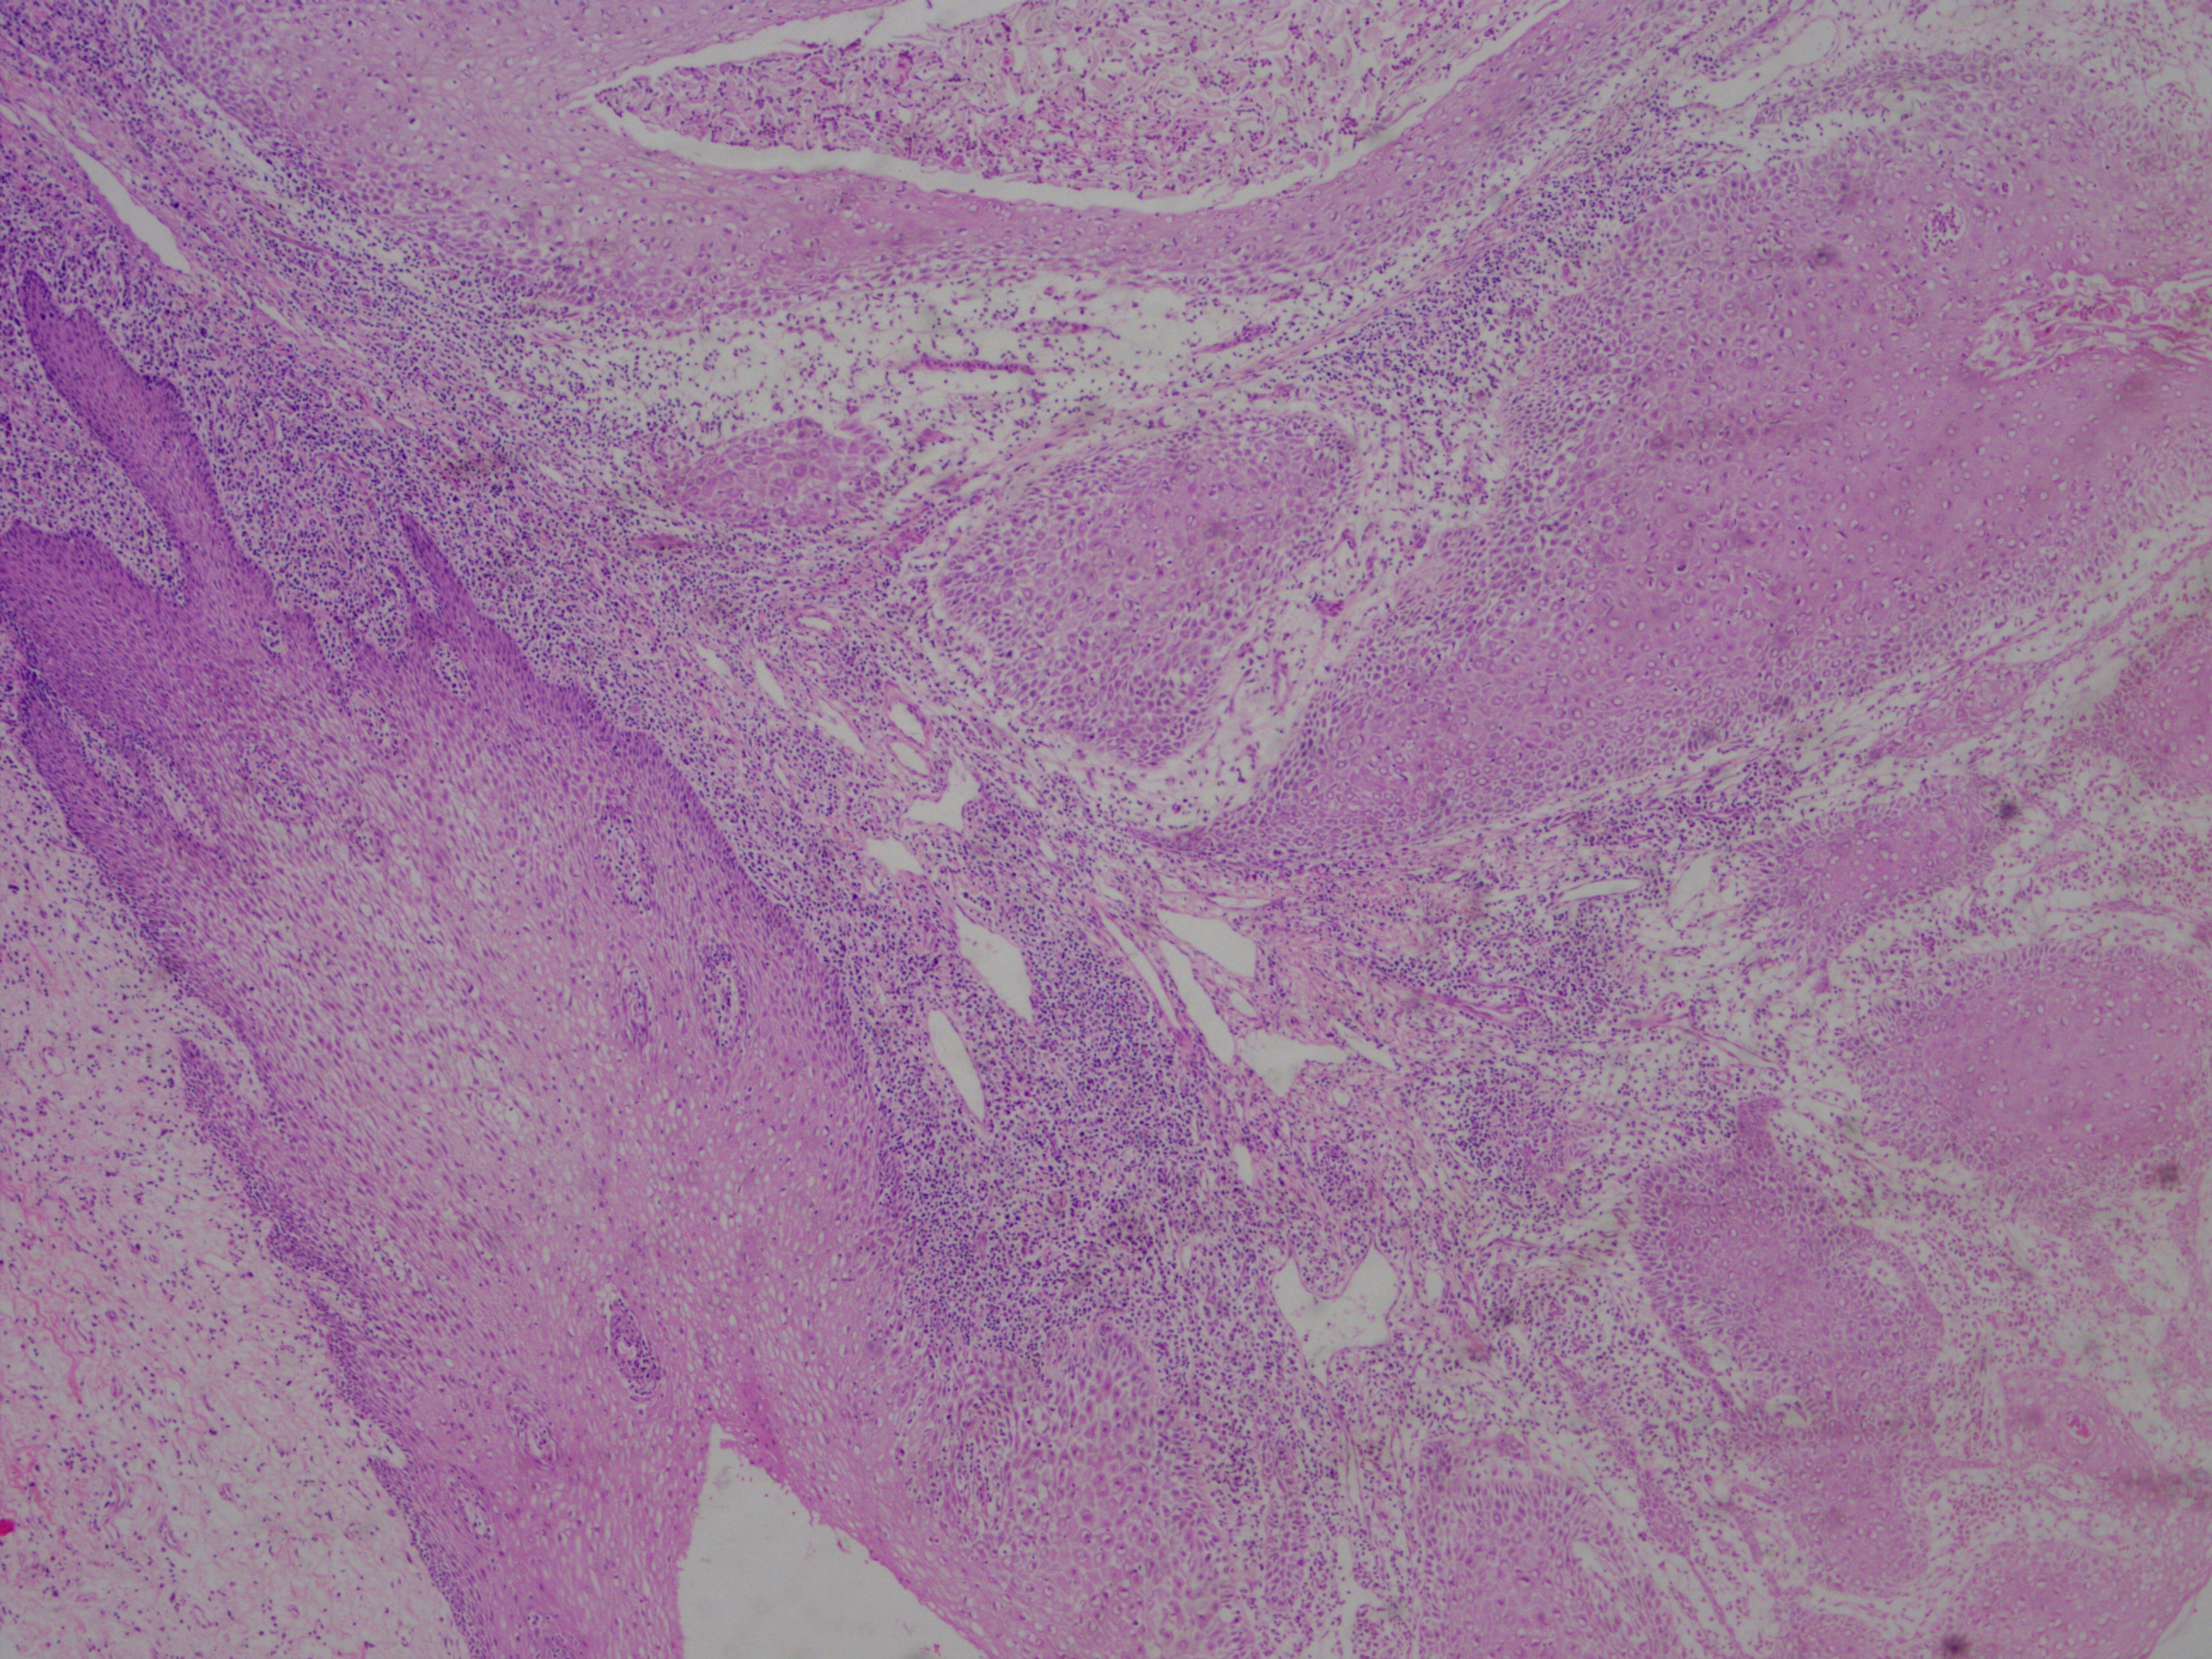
Image 1: H&E stain, 4× objective.
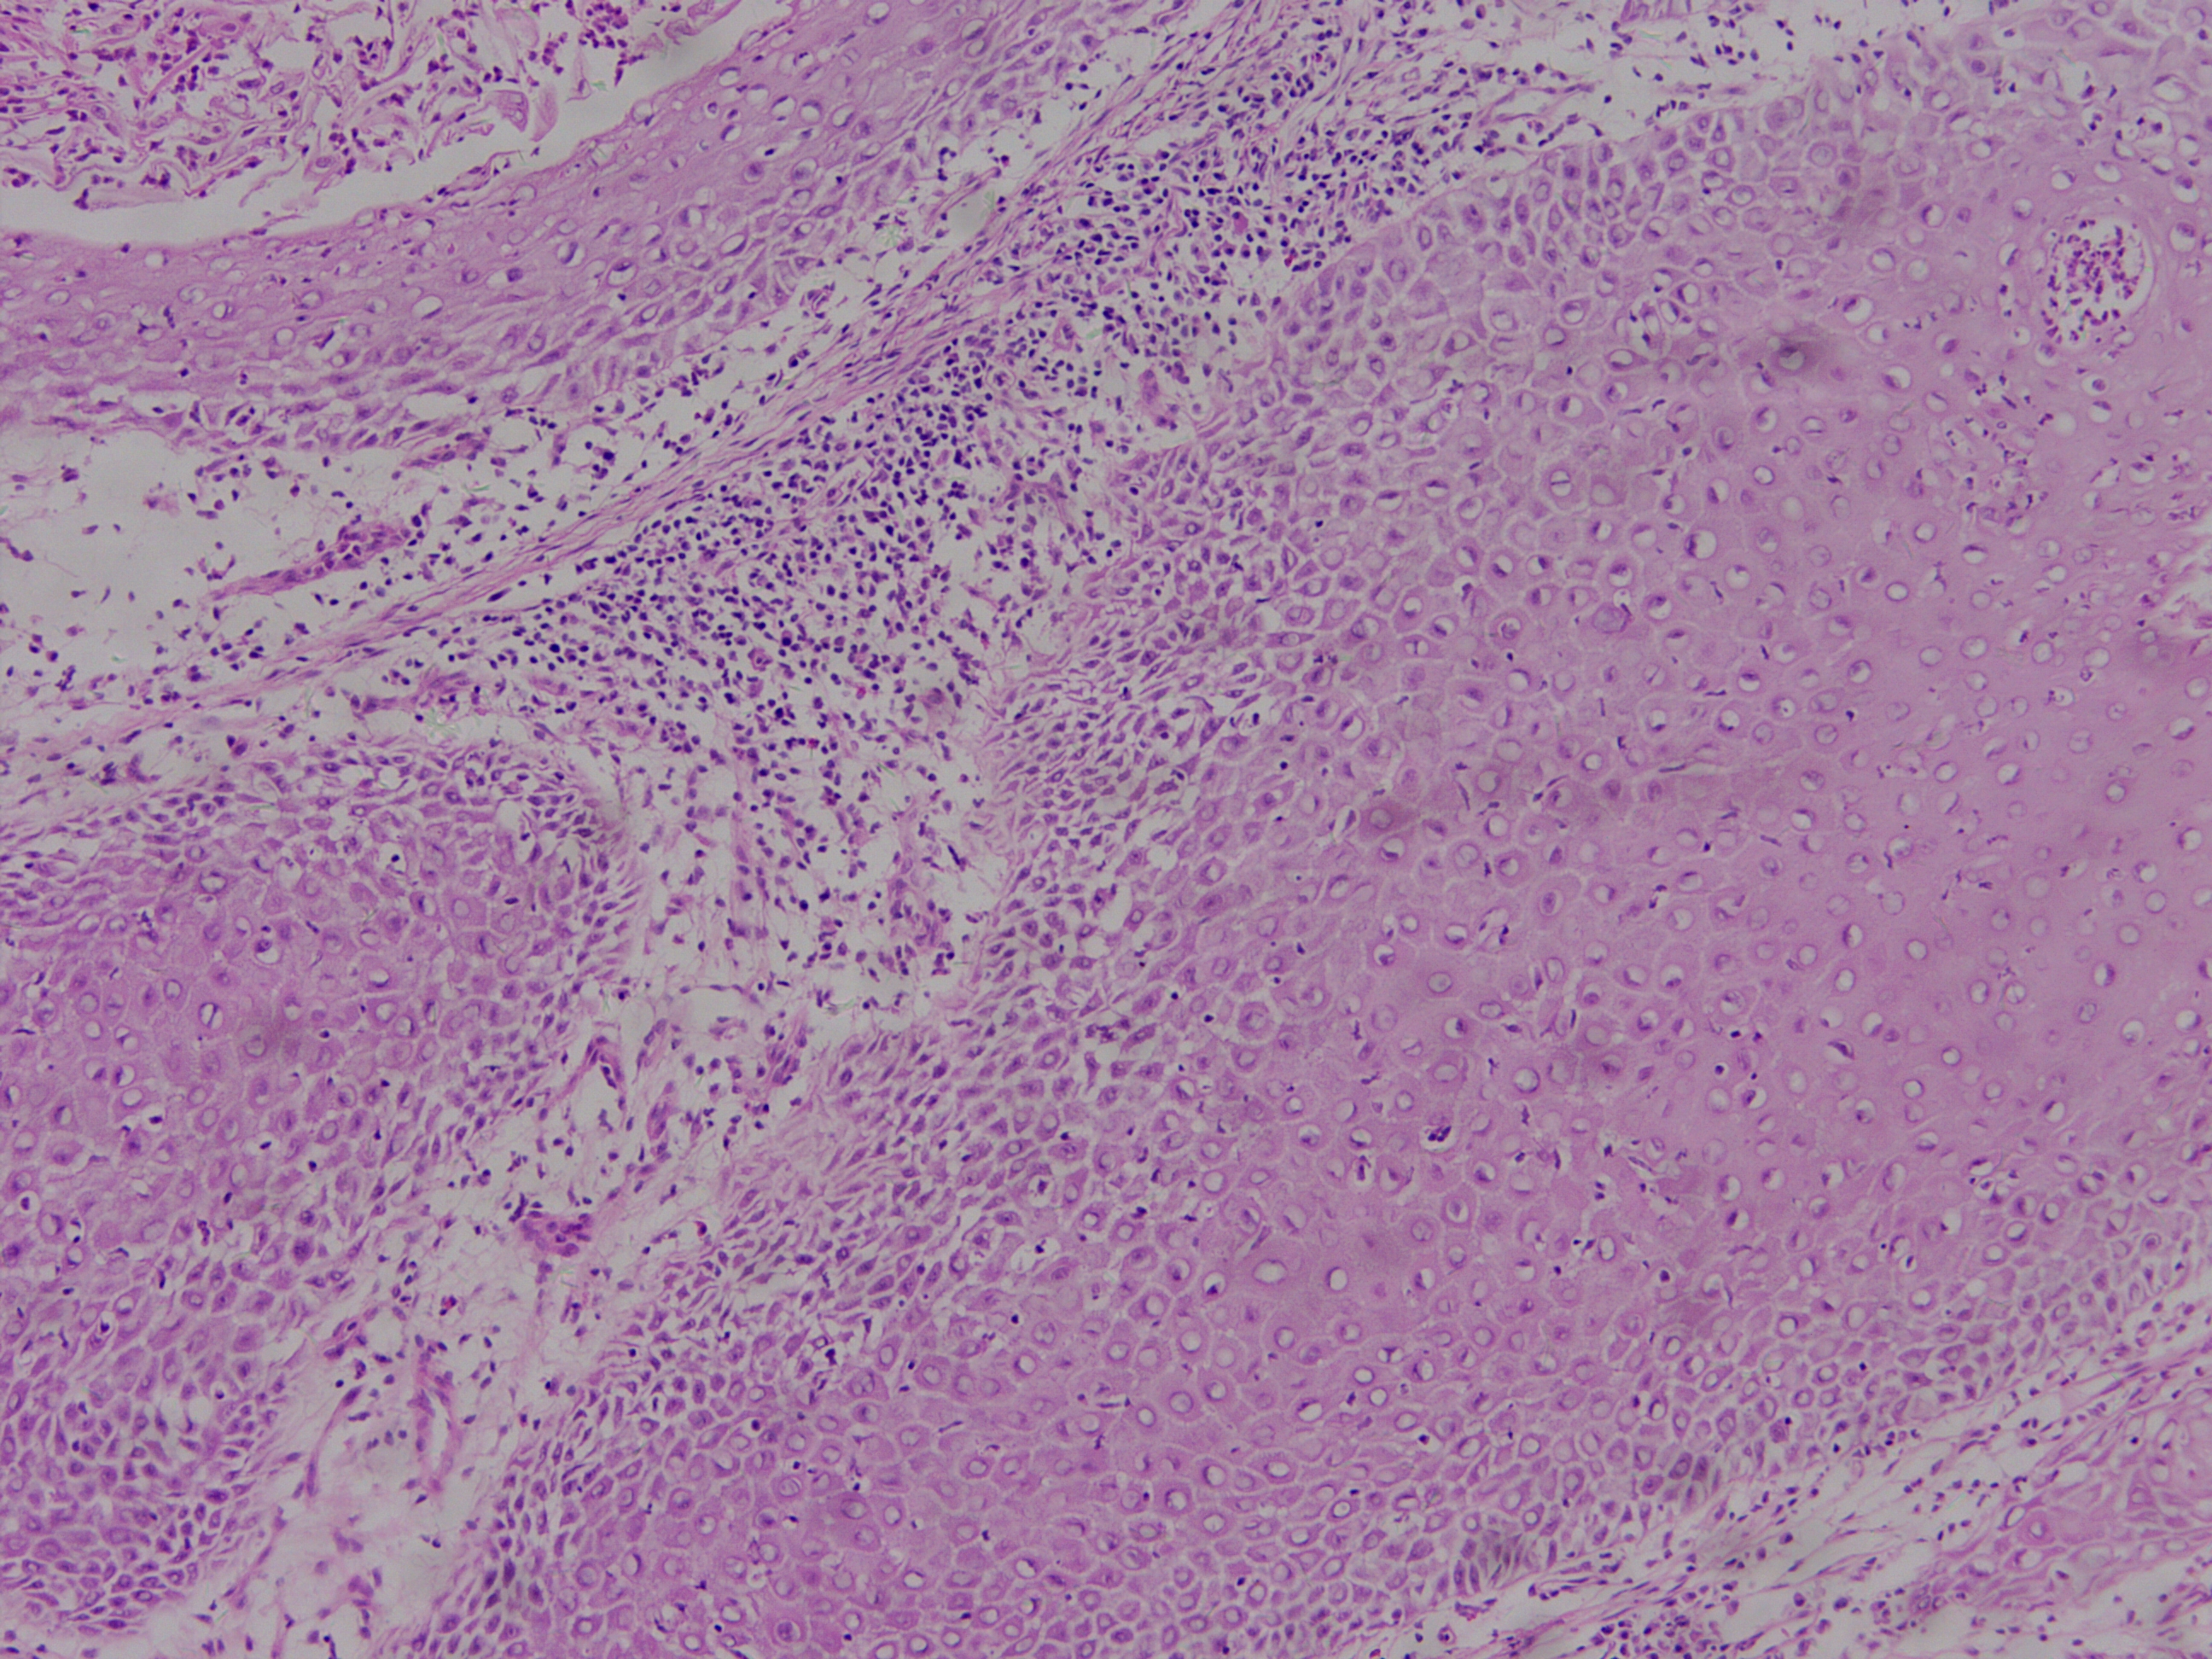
Image 2: H&E stain, 10× objective.
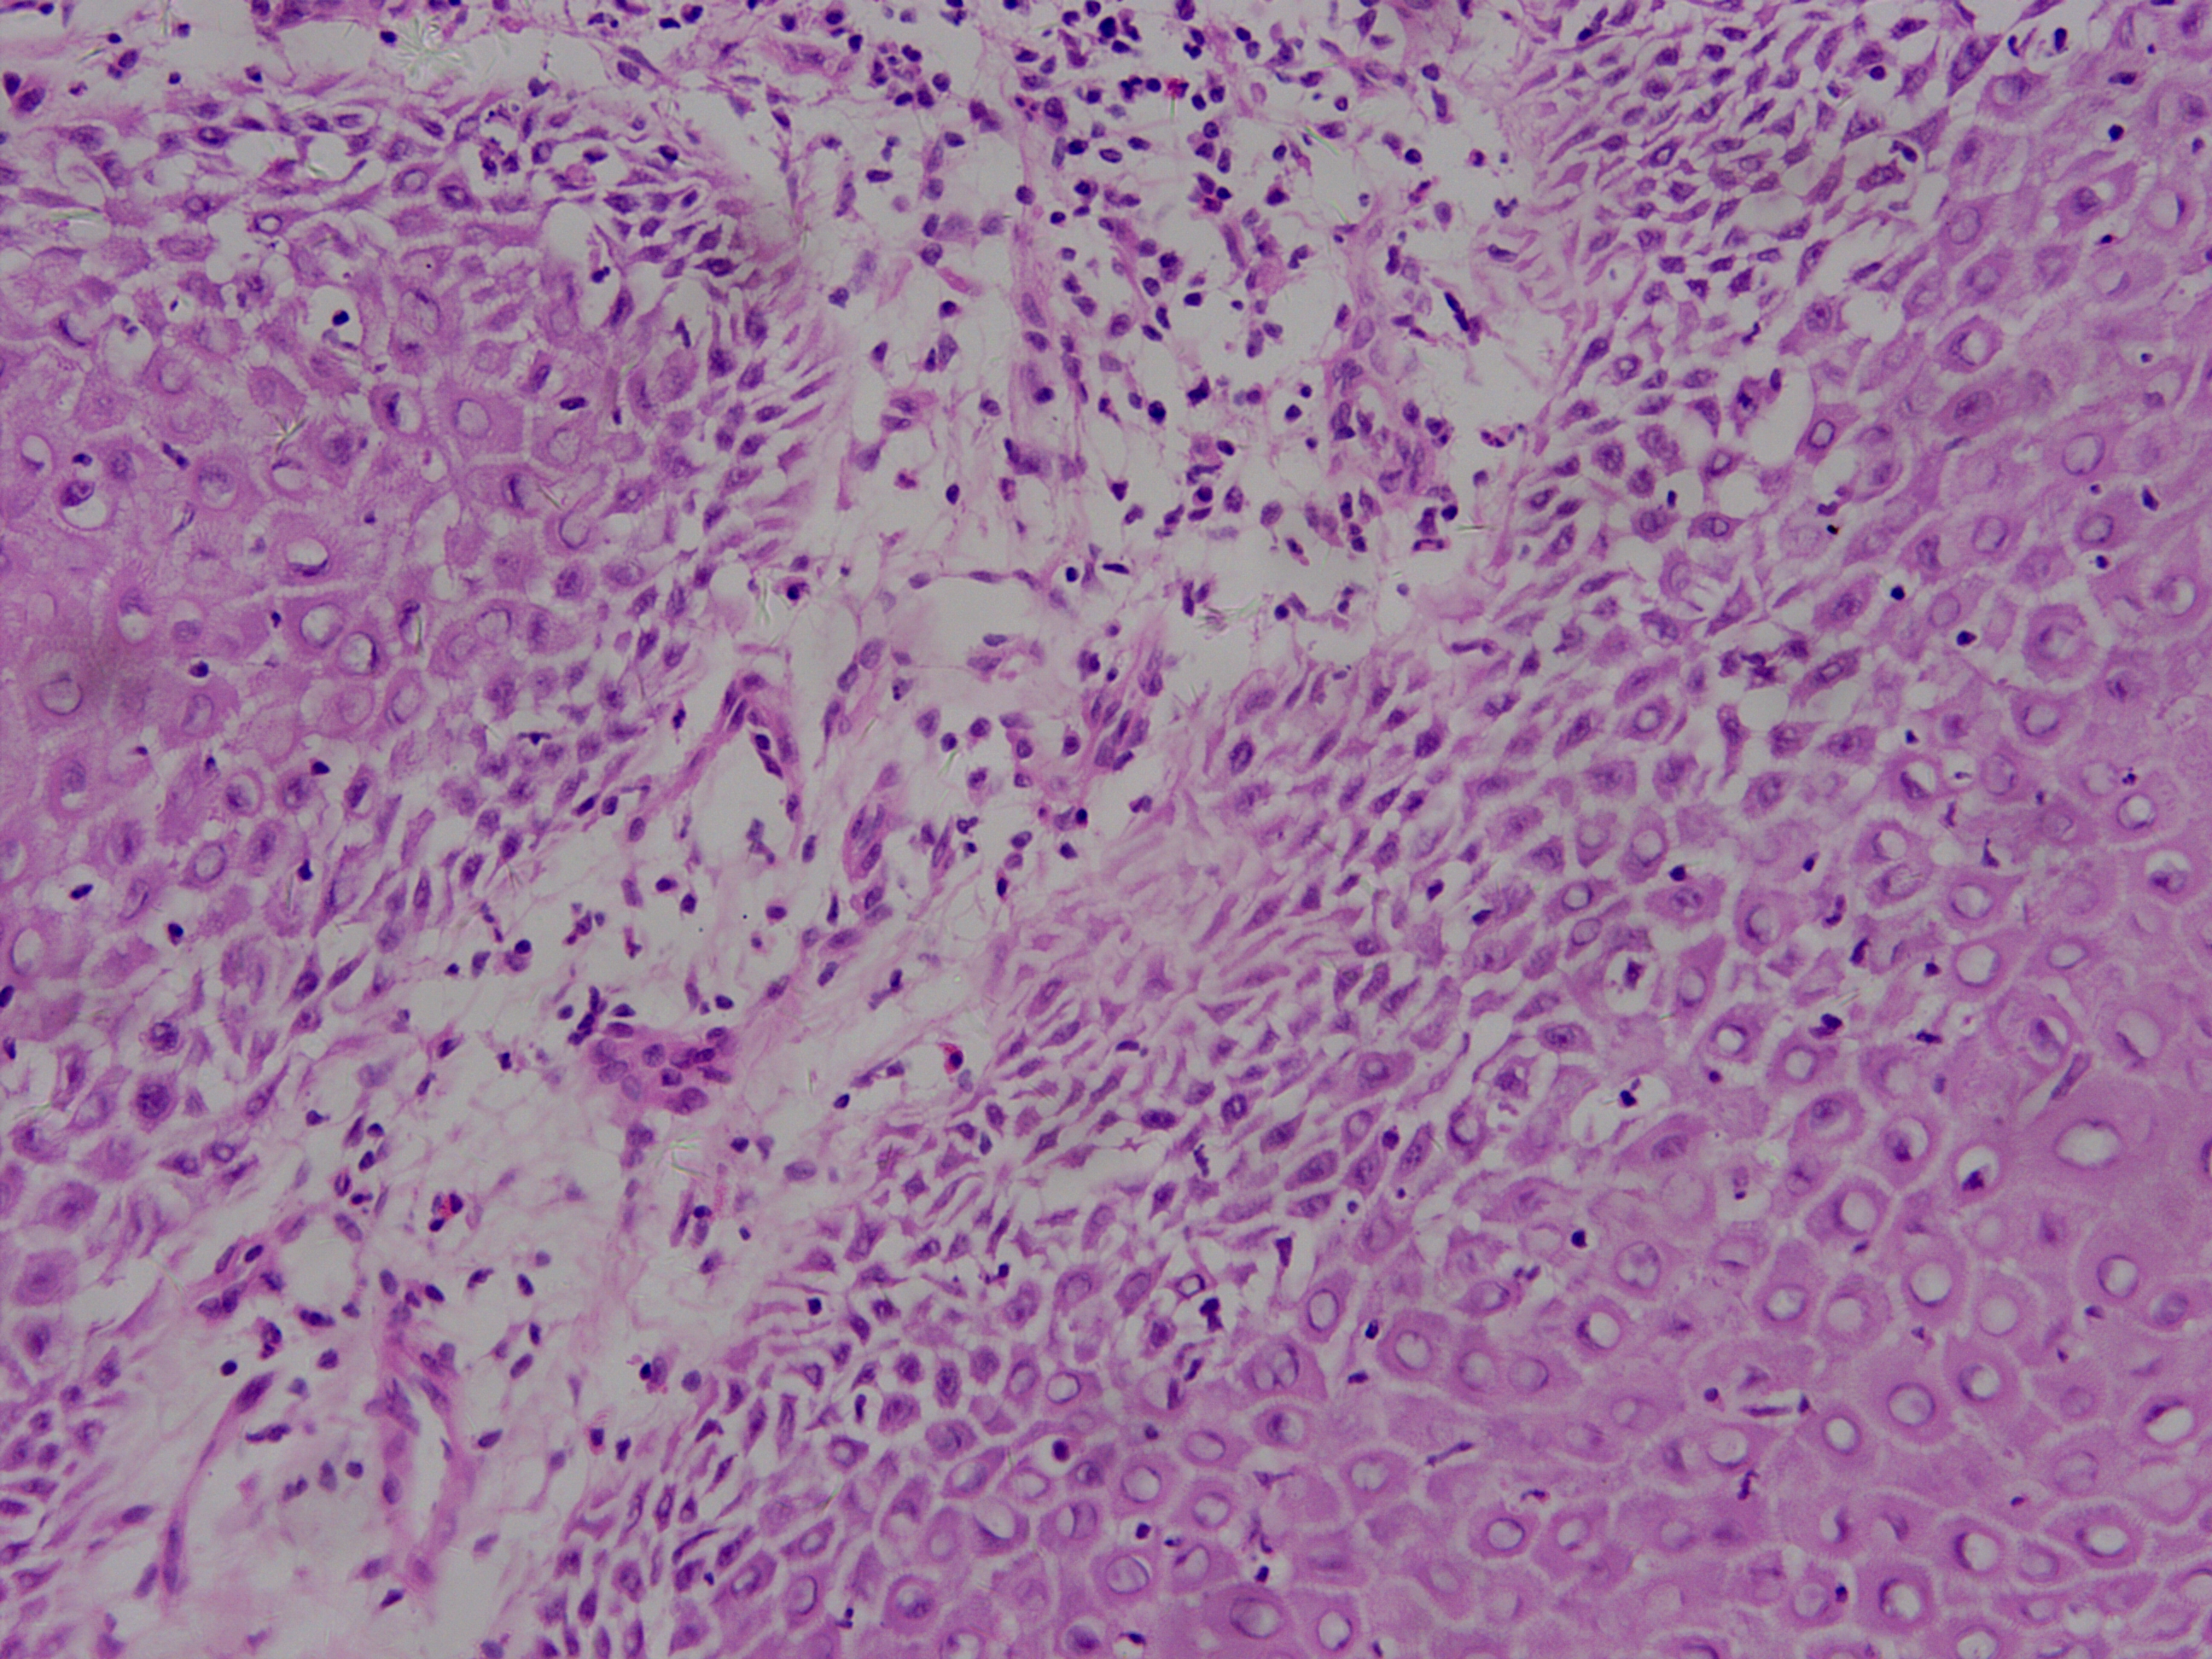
Image 3: H&E stain, 20× objective.
H&E section from the tongue showing the lesion.
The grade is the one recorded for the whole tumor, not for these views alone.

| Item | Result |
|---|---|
| Diagnosis | oral squamous cell carcinoma |
| Tumor differentiation | well differentiated |